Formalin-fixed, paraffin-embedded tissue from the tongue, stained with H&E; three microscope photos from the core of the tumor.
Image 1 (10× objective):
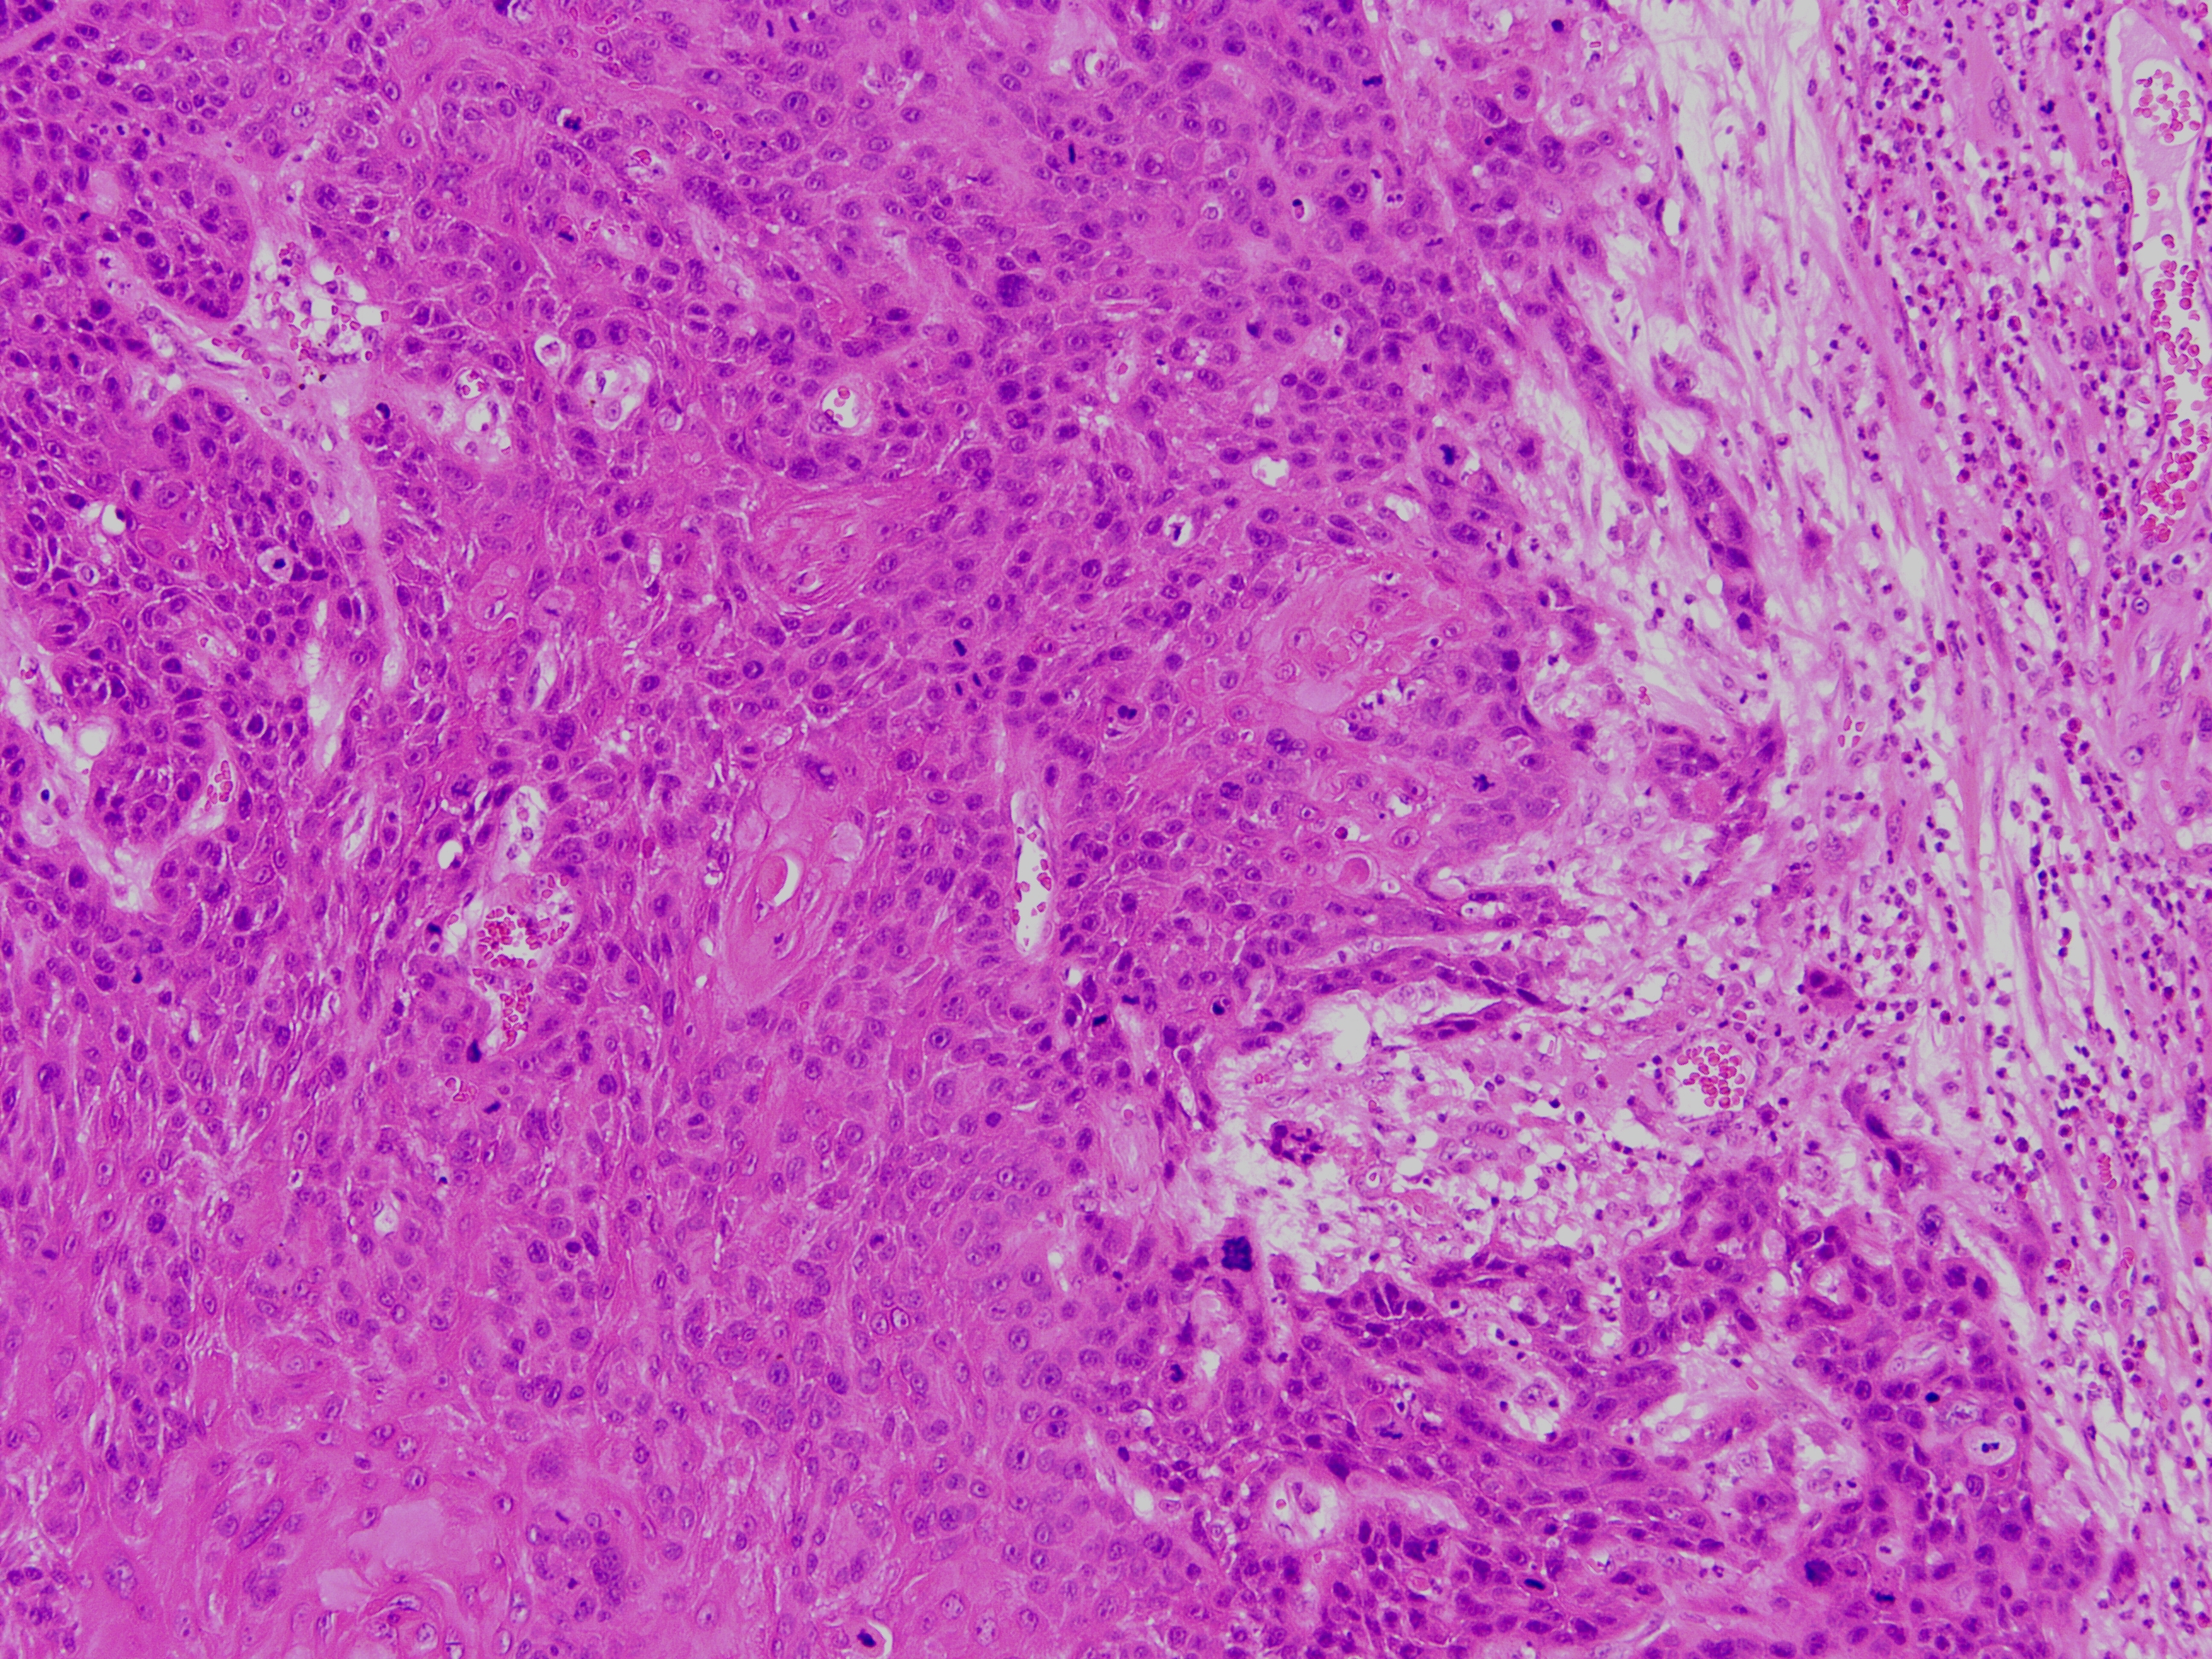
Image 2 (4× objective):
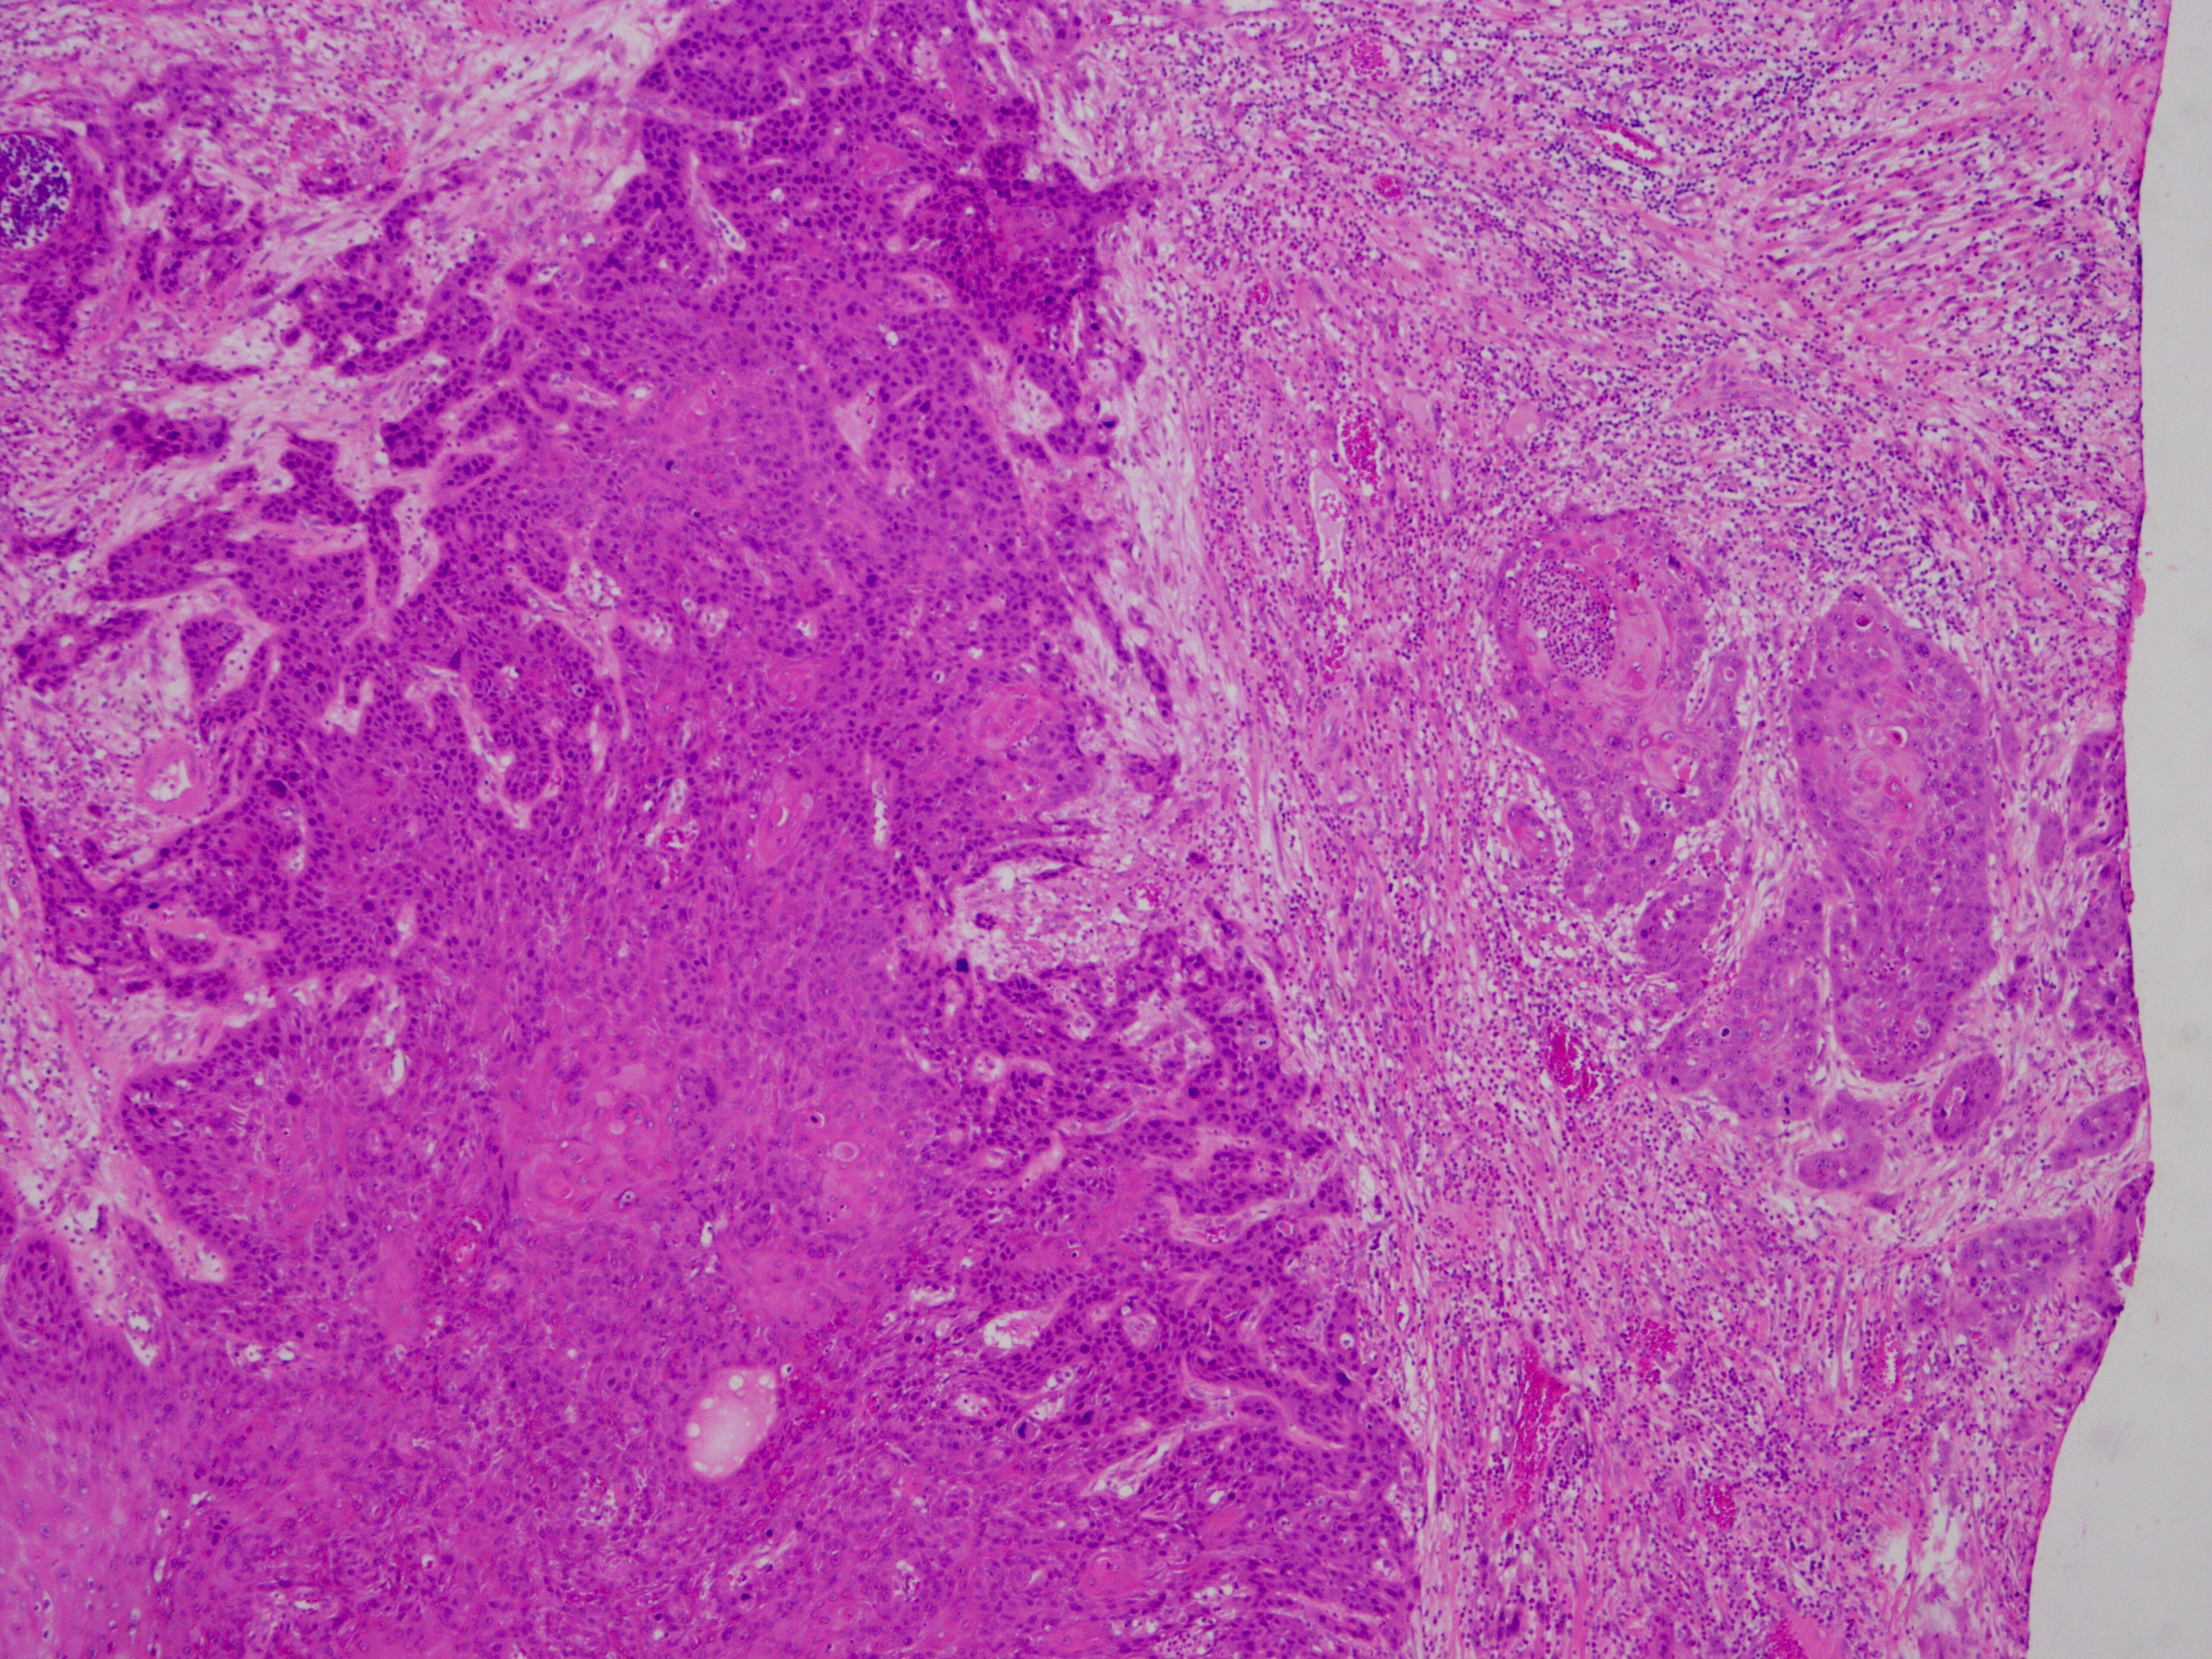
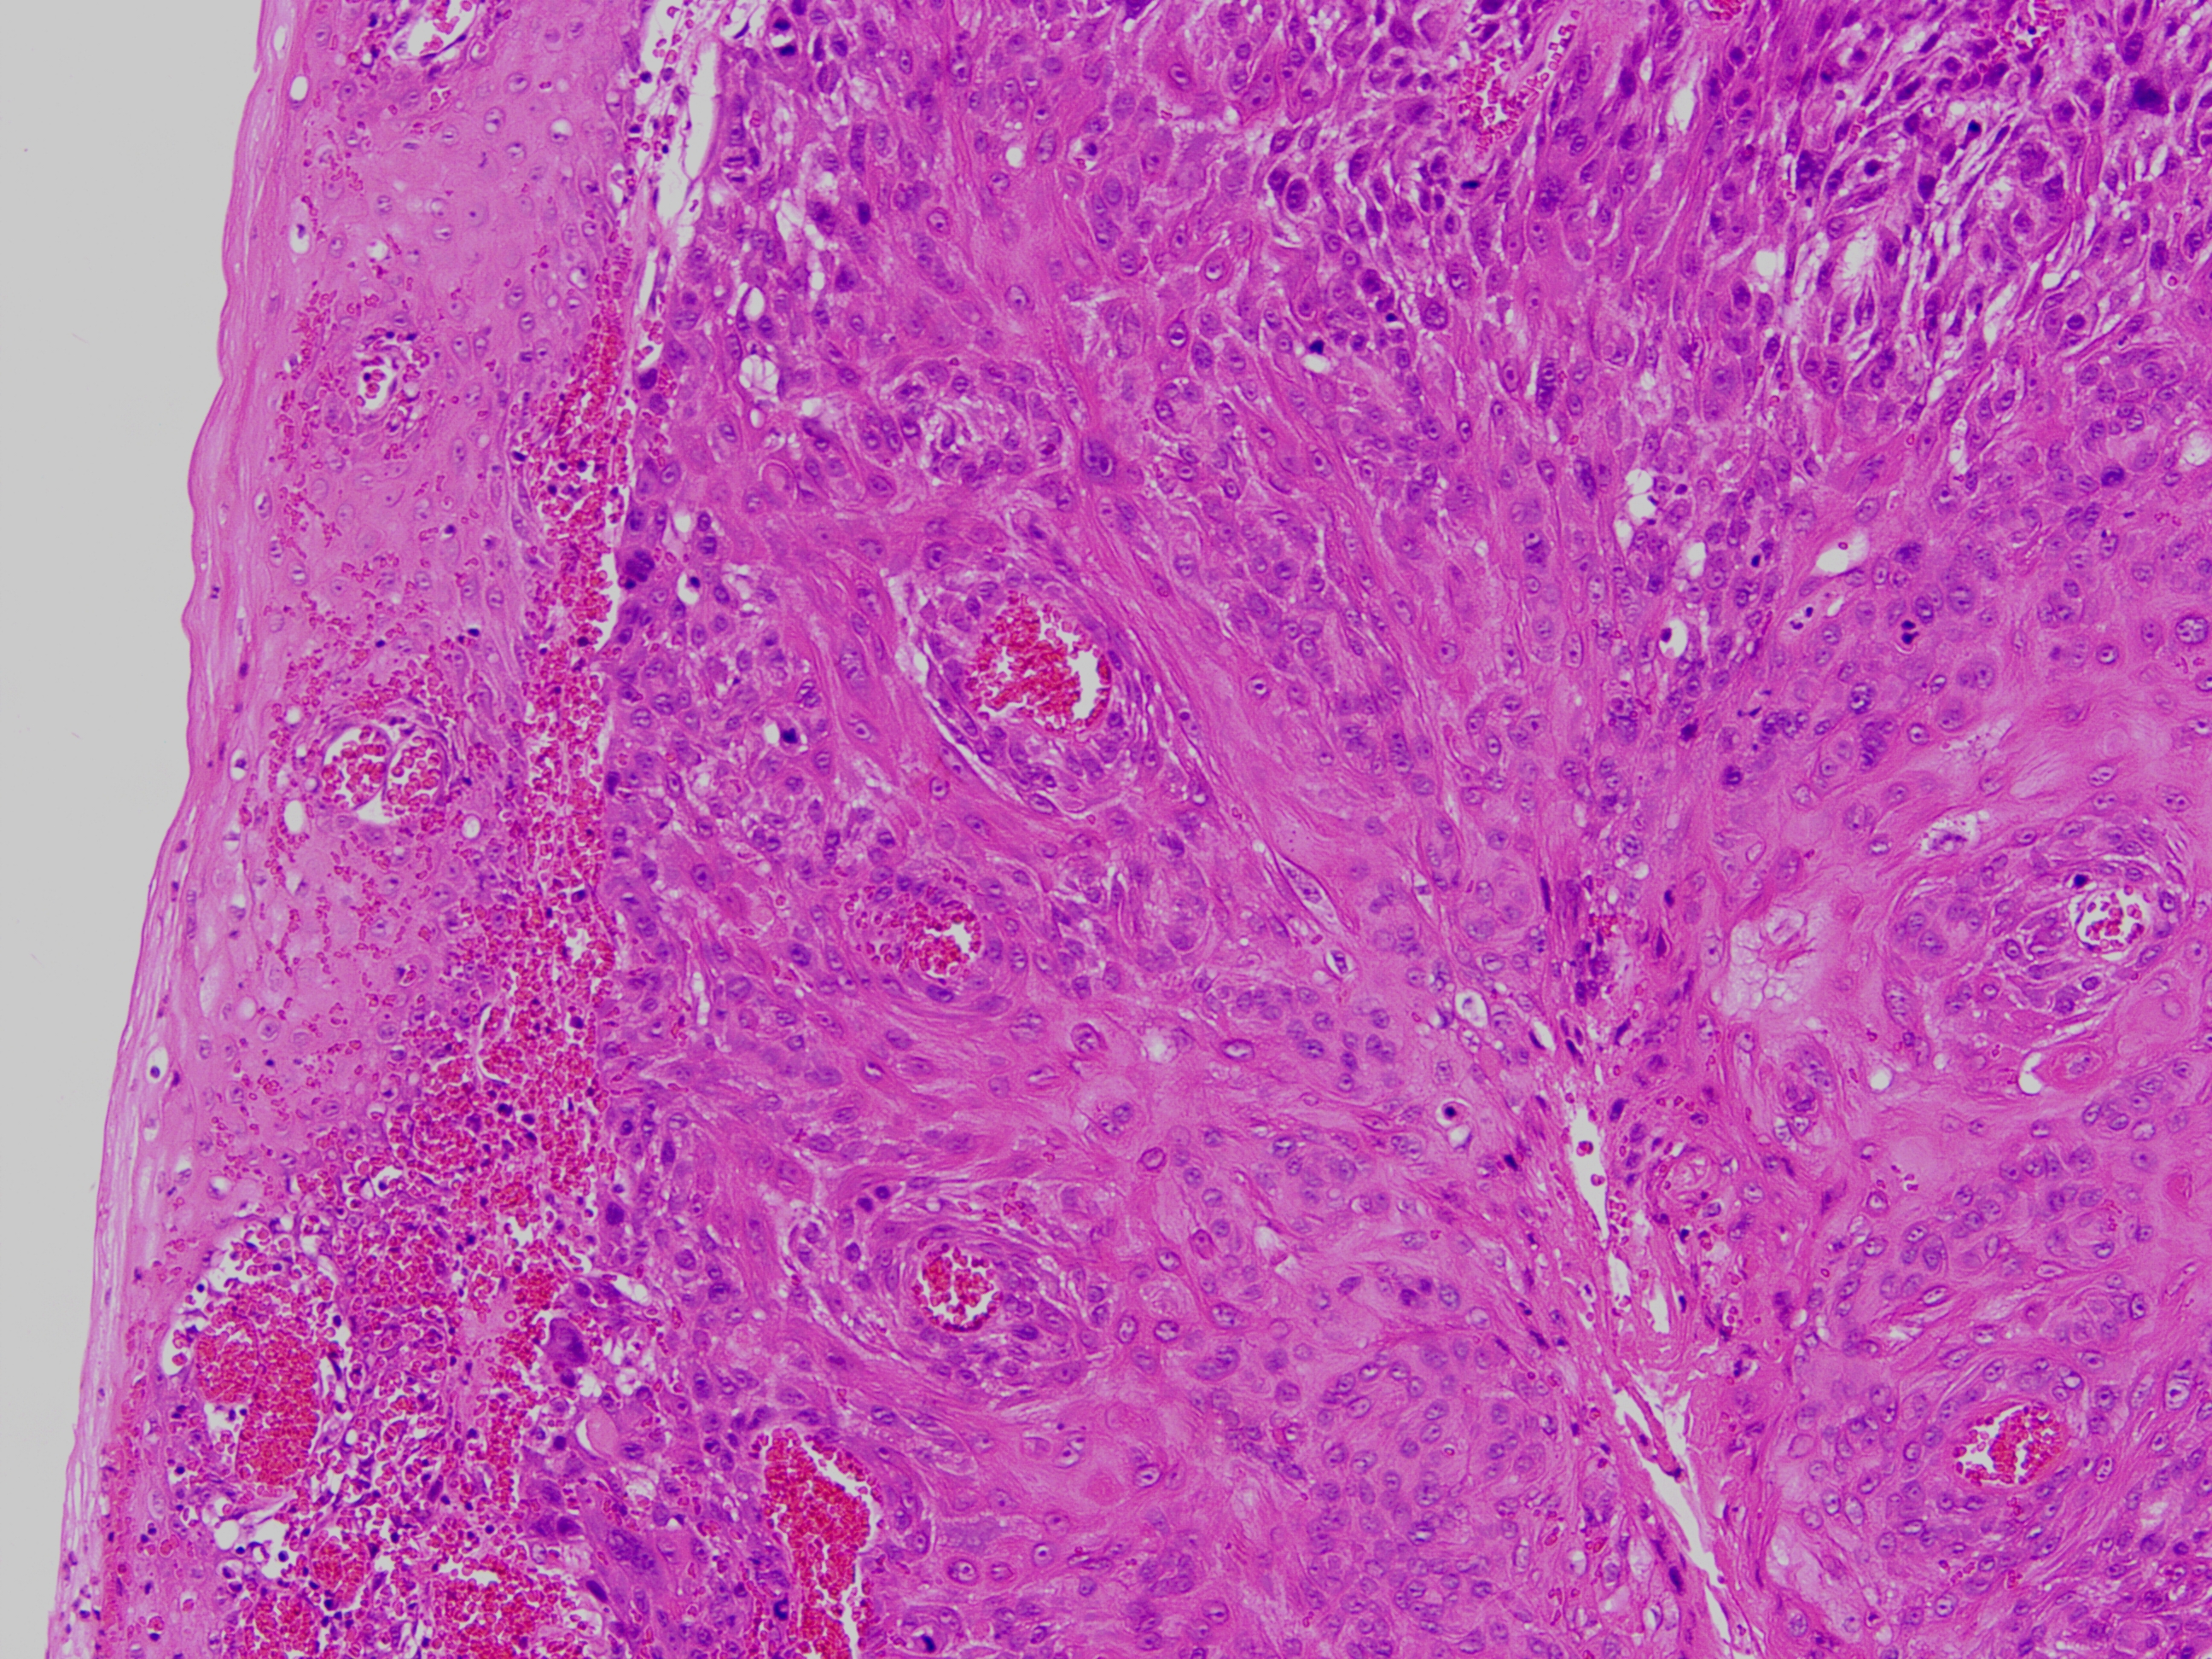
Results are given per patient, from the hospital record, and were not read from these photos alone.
{"diagnosis": "squamous cell carcinoma", "differentiation": "moderately differentiated", "recorded_in_chart": {"perineural_invasion": false, "vascular_invasion": false, "resection_margin": "negative"}}